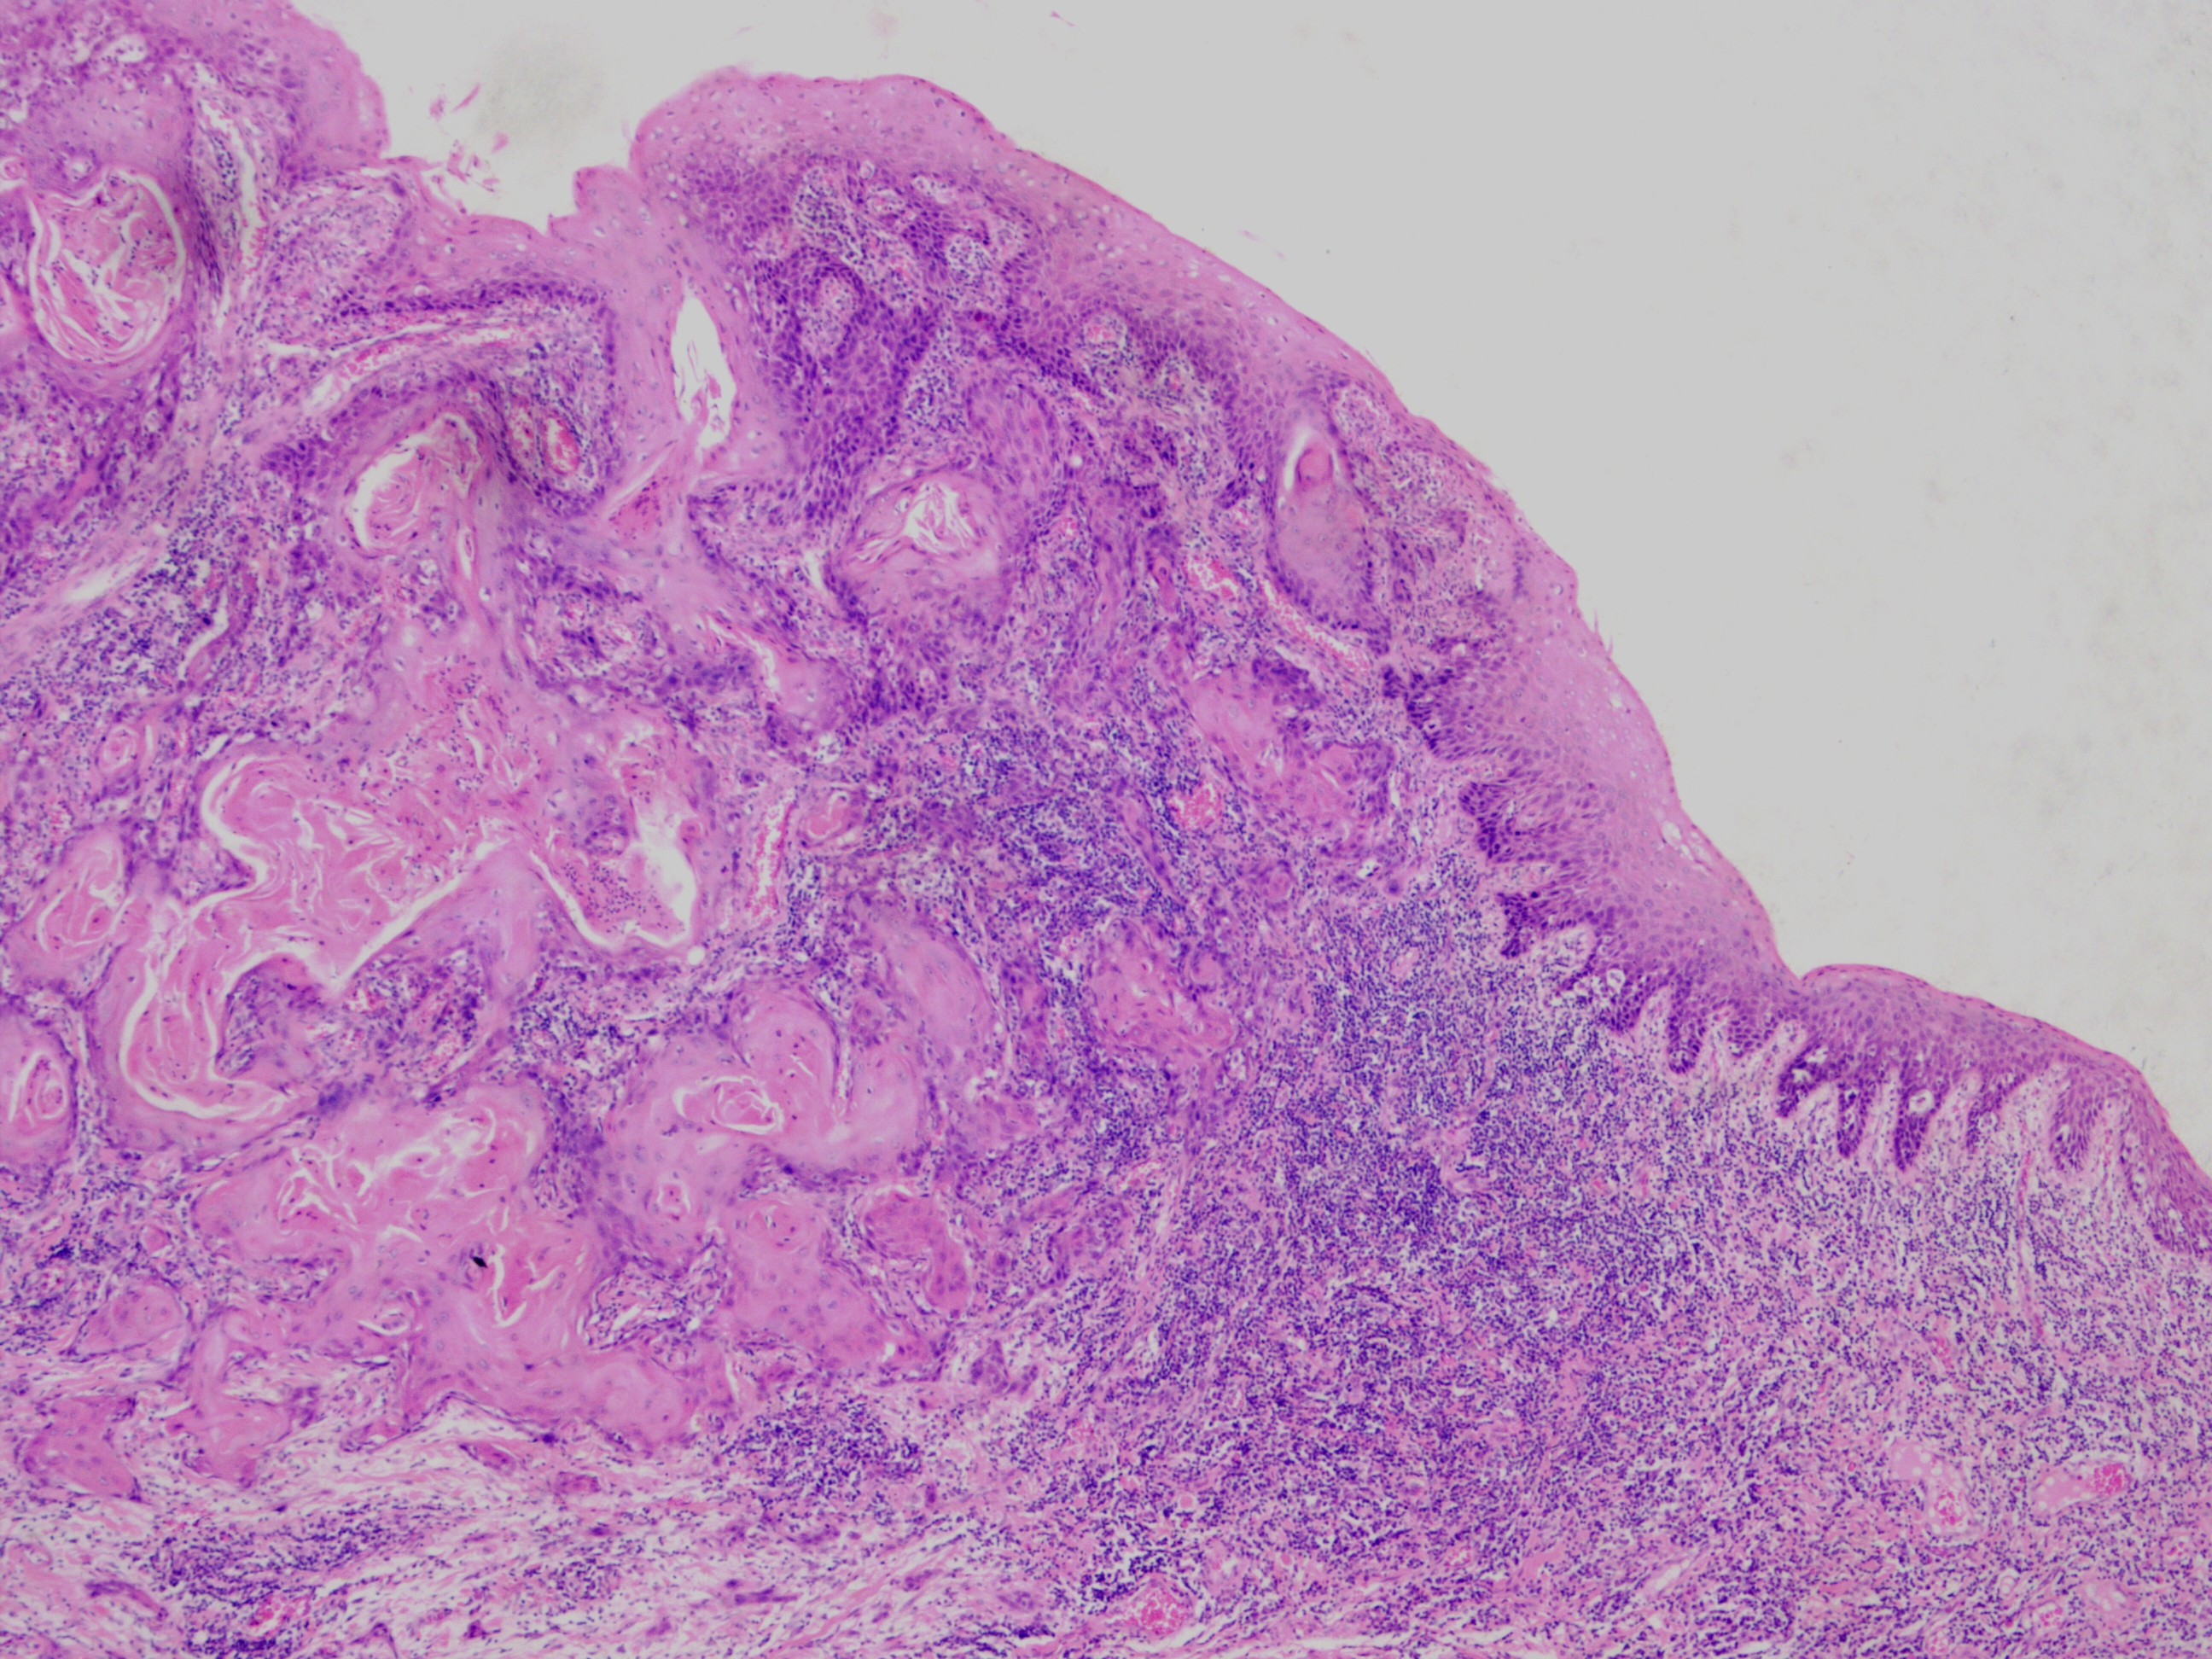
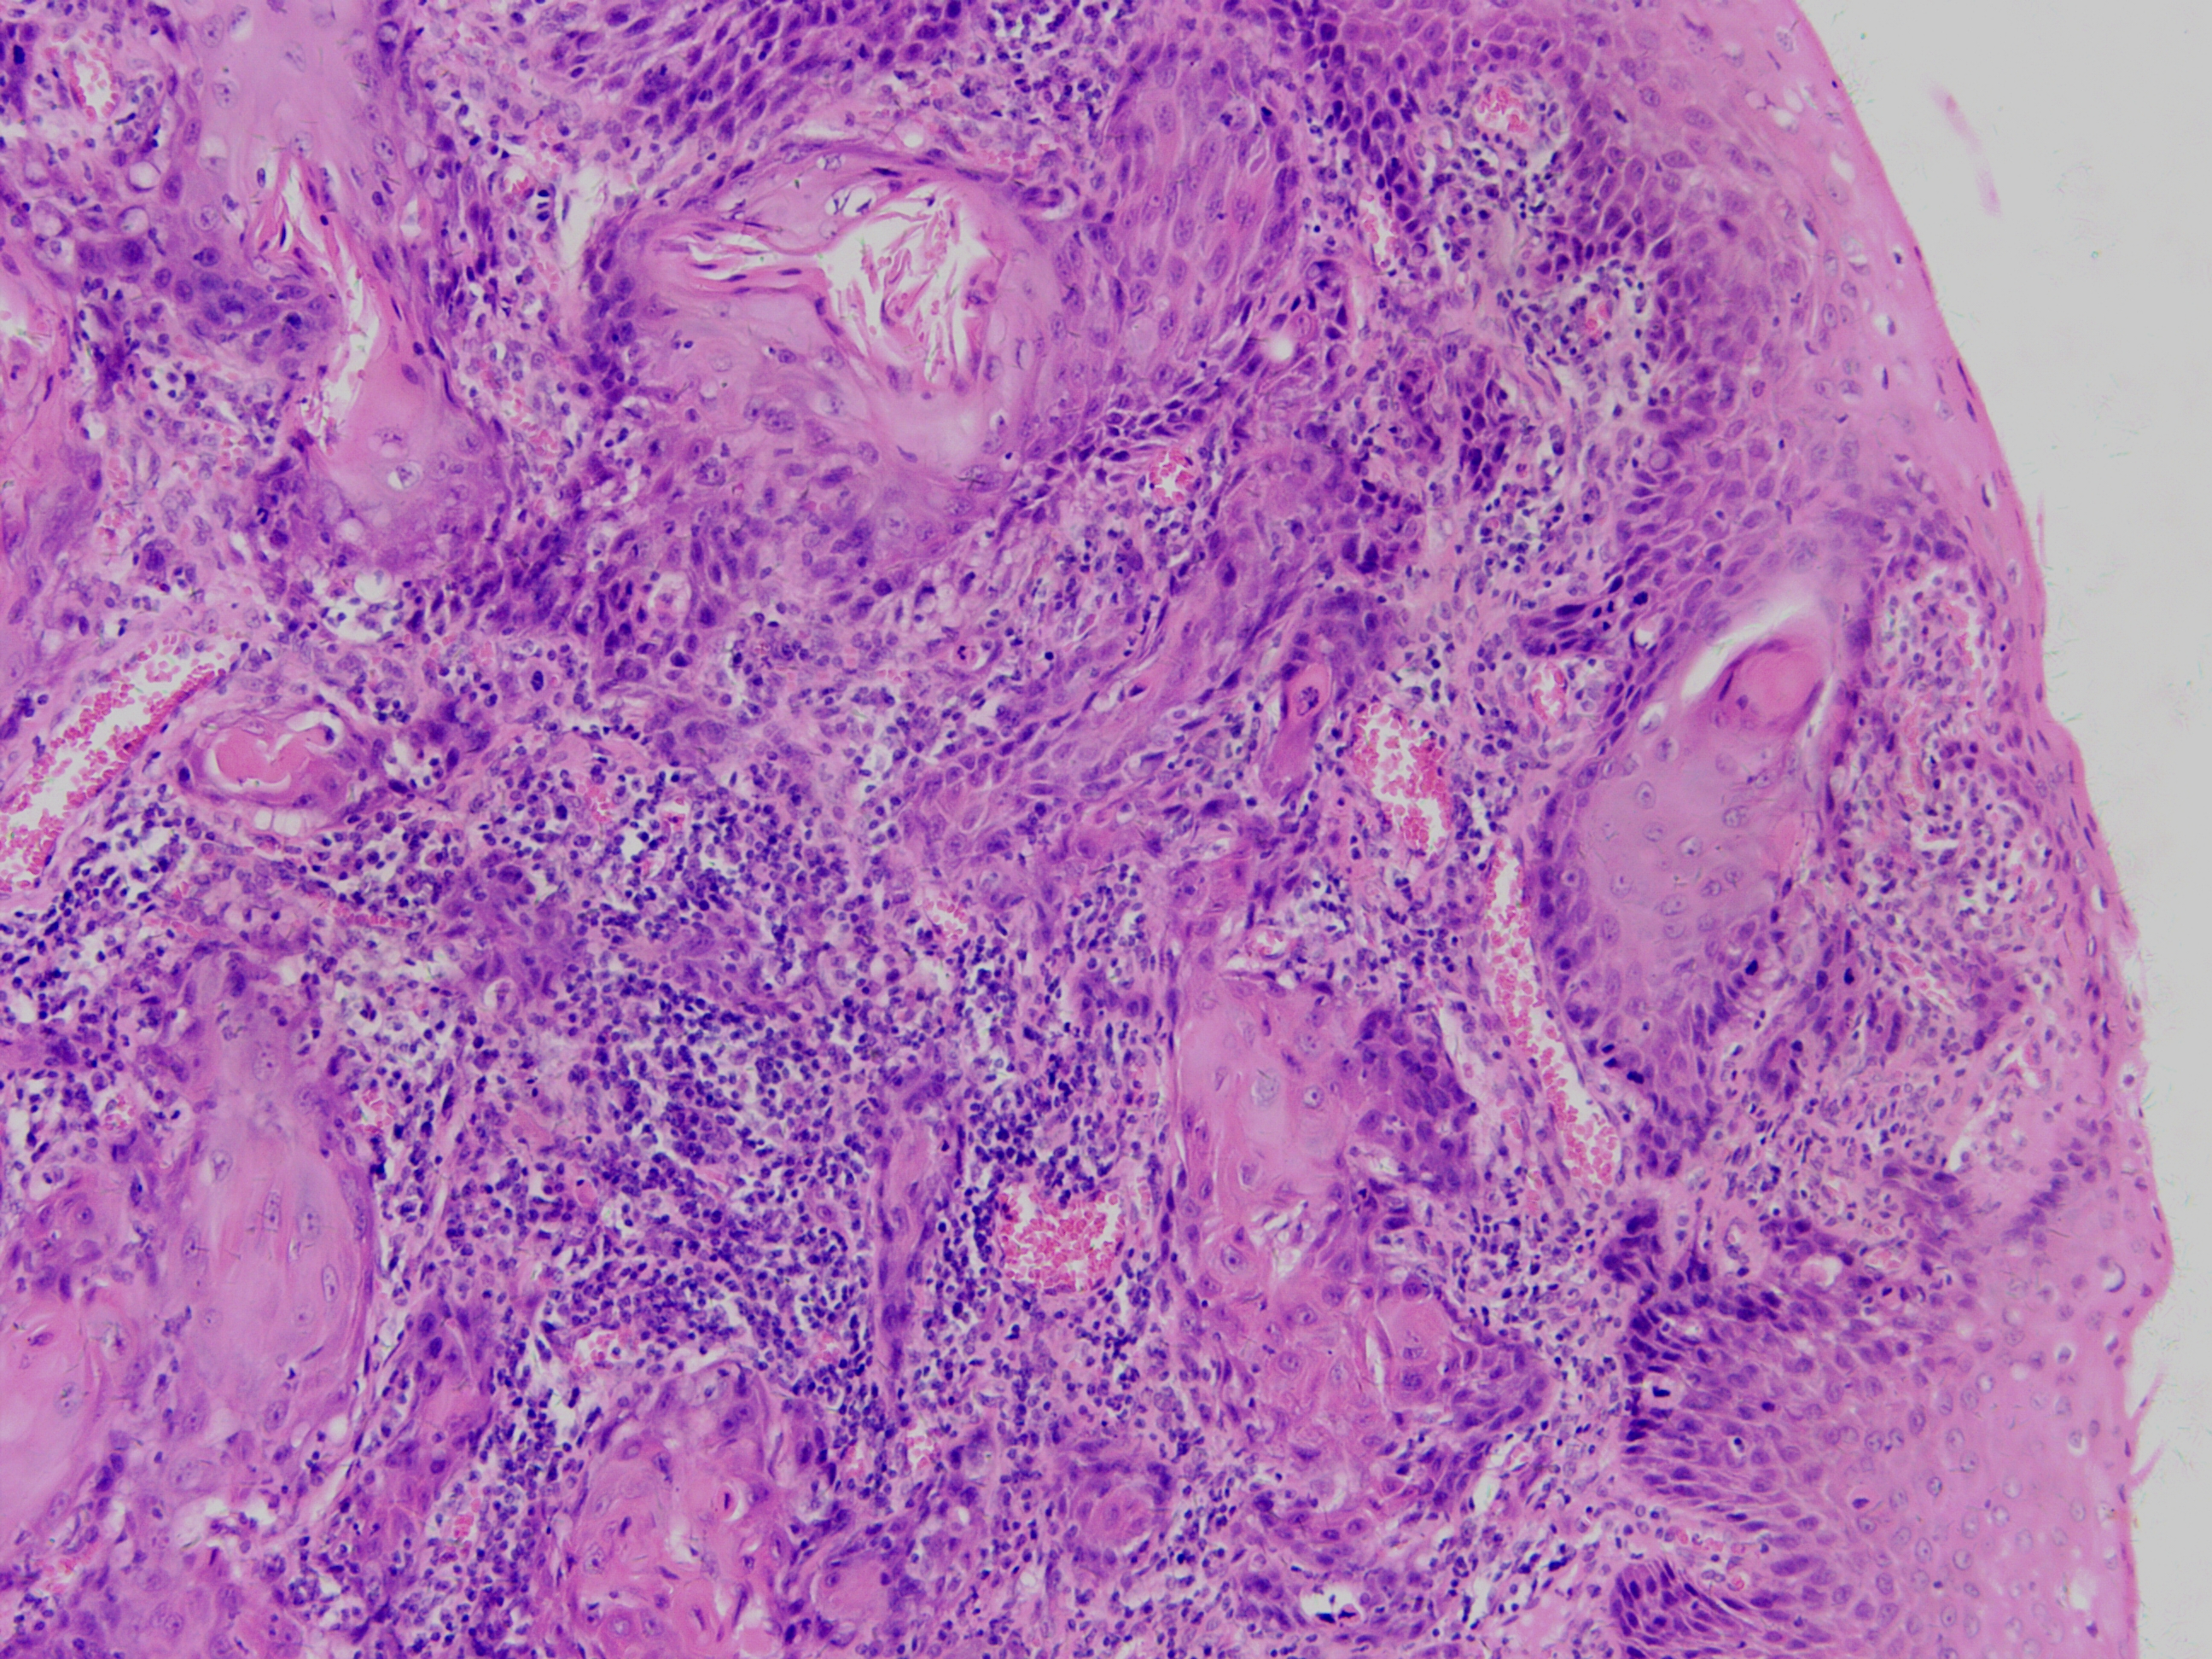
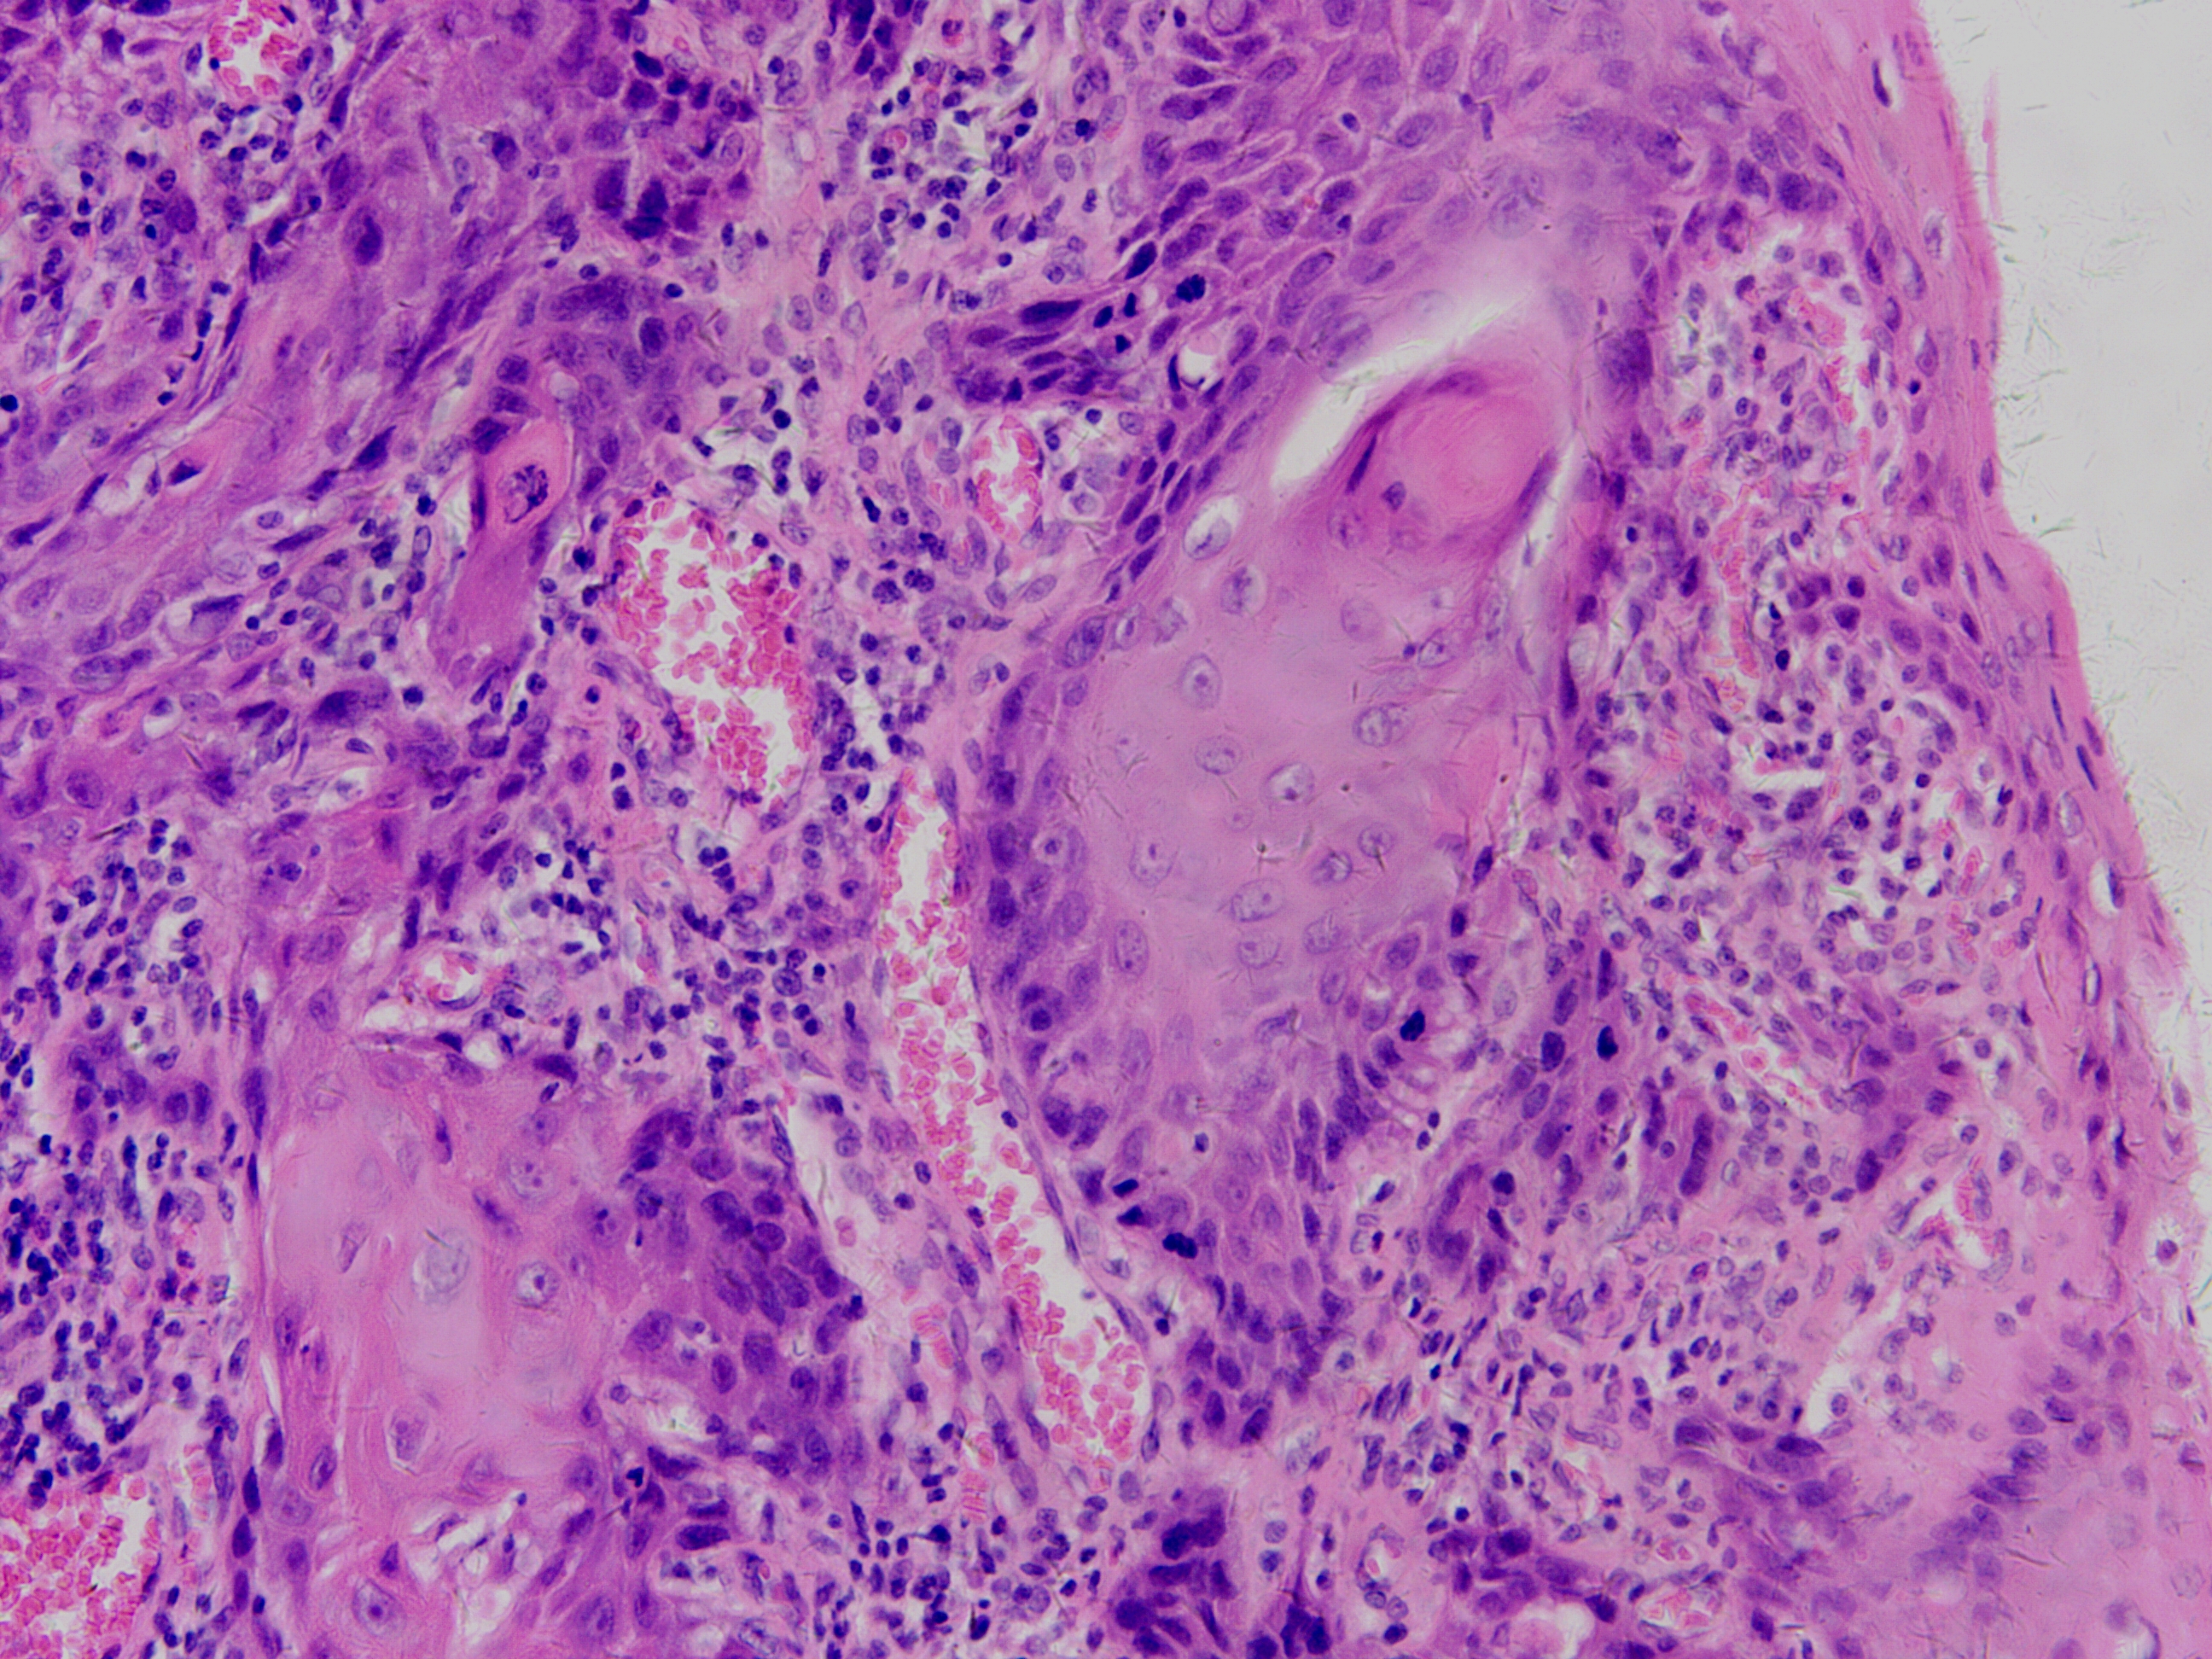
H&E-stained tissue from a patient who had surgery for a lesion of the buccal mucosa. The photos show the lesion with objectives of 4×, 10× and 20×, in that order.
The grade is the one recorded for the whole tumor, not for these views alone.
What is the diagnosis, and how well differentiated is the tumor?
Oral squamous cell carcinoma, well differentiated.